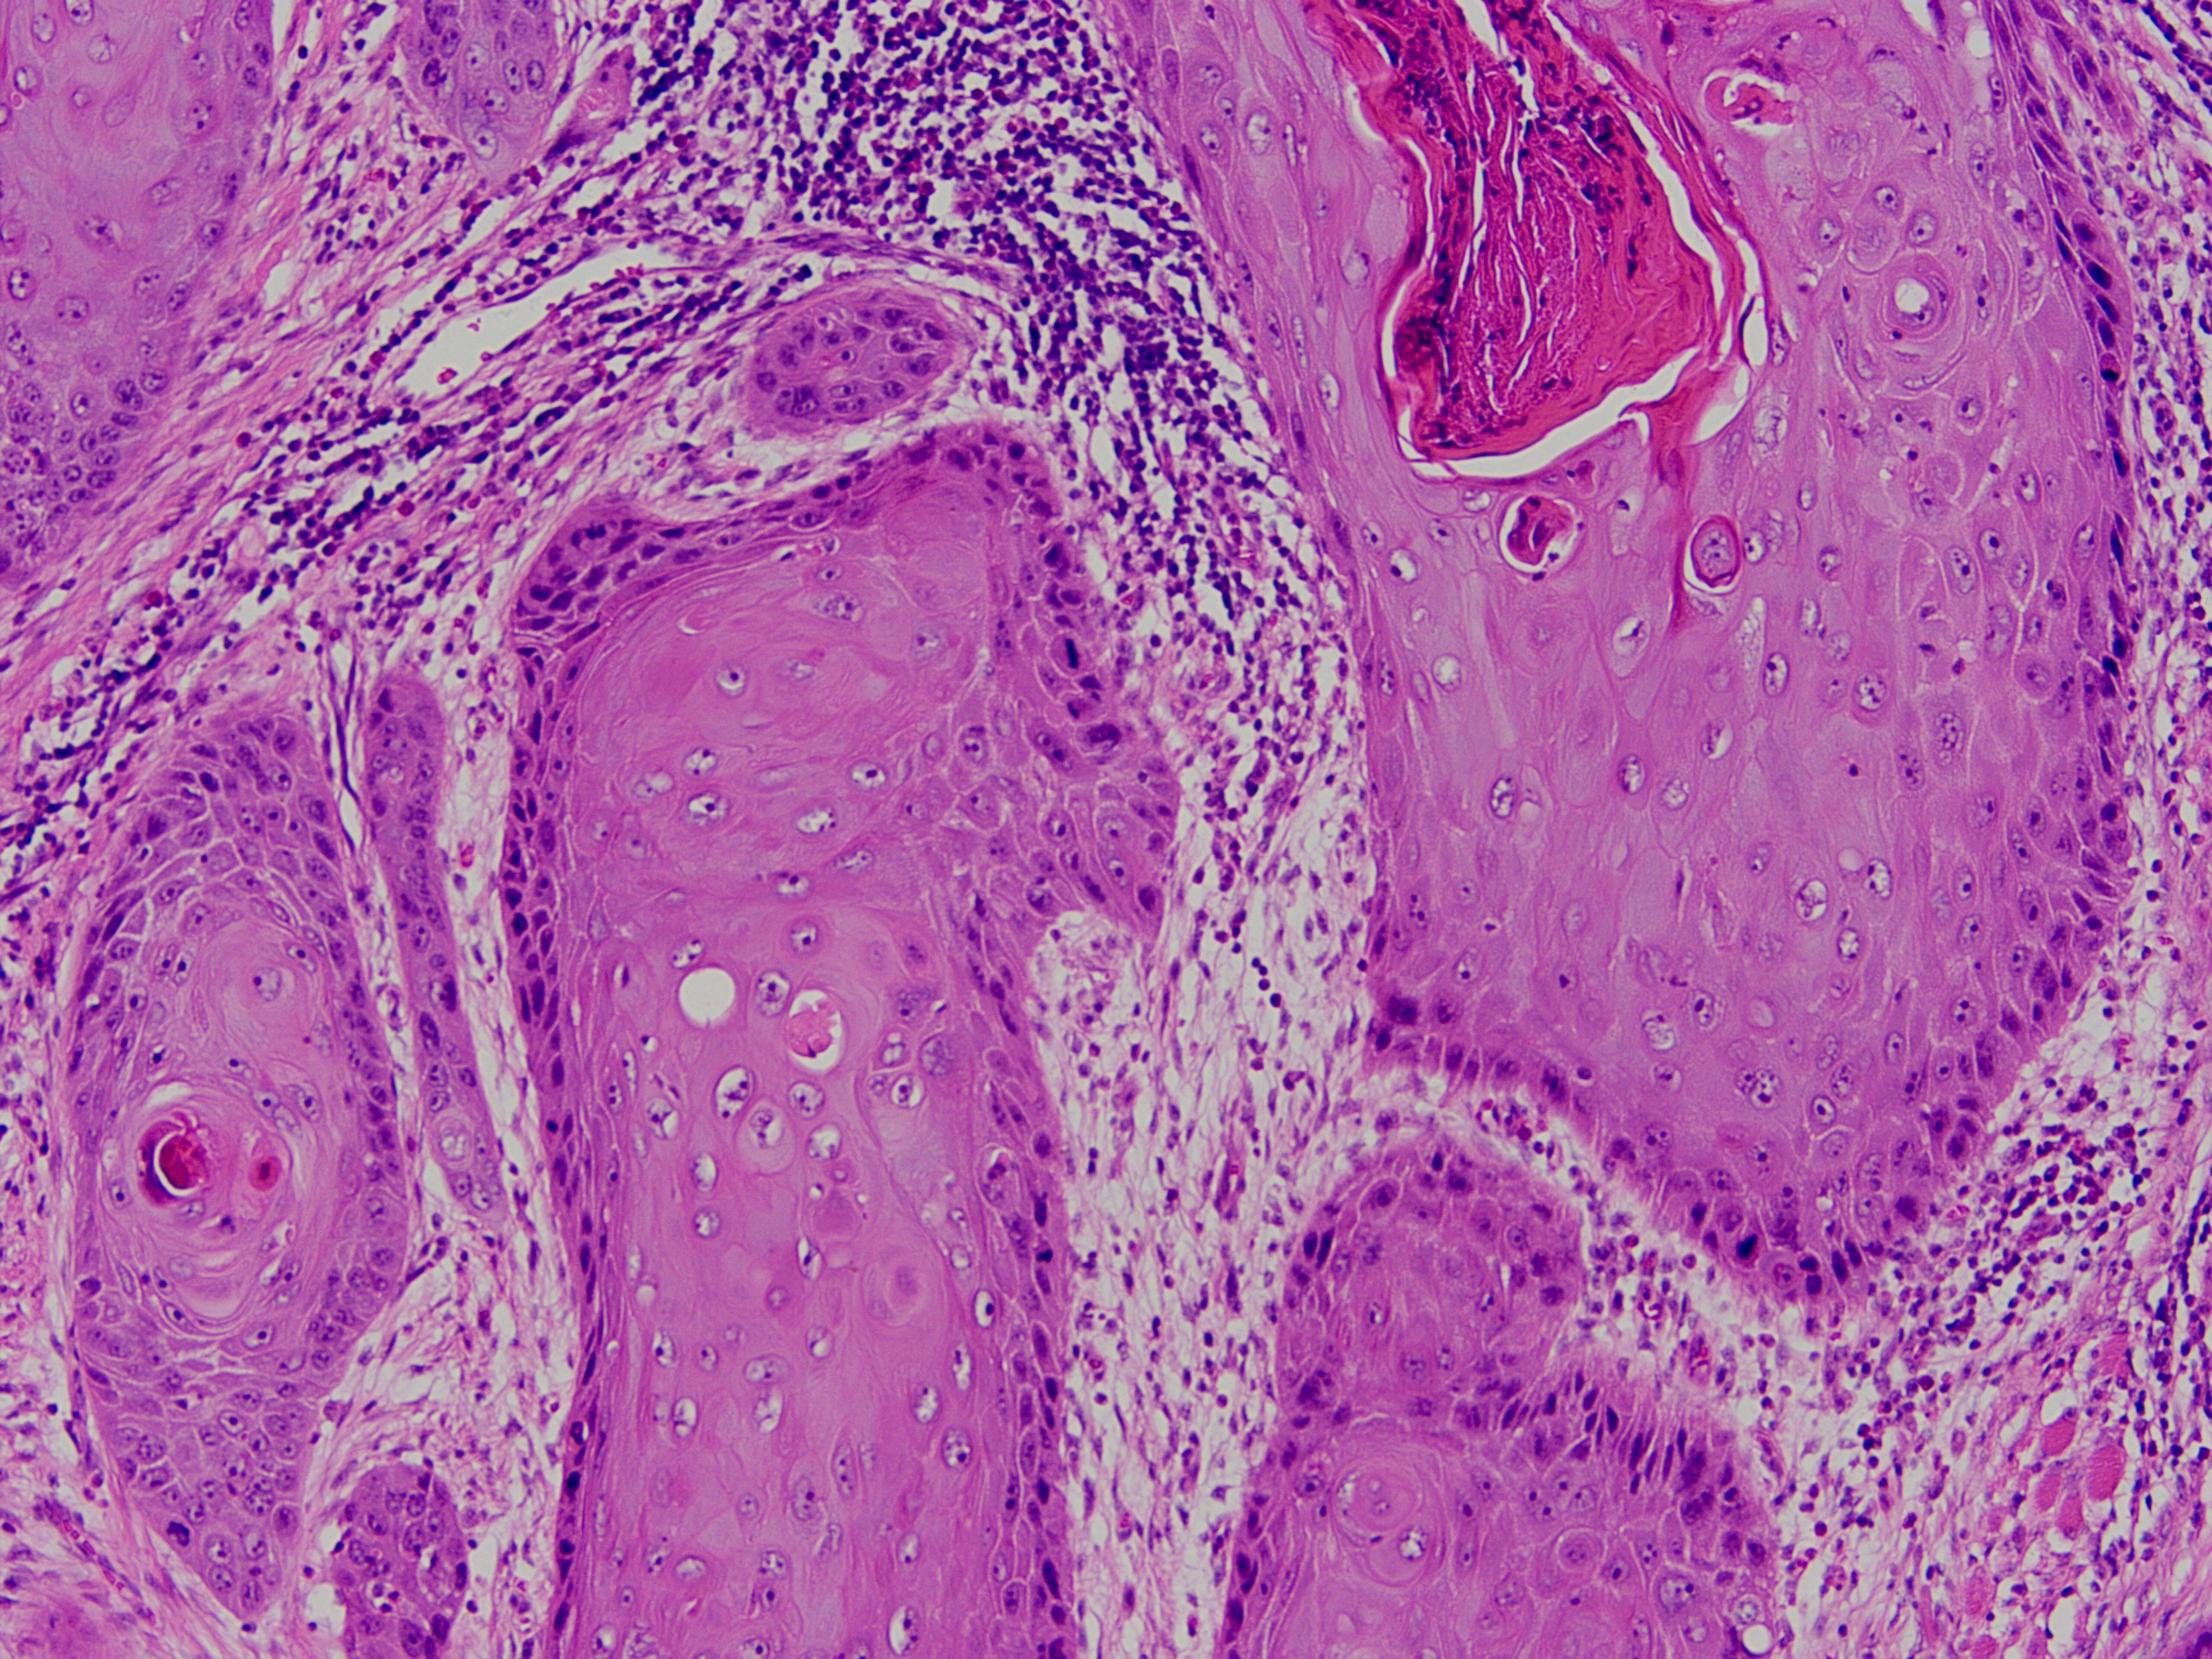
(H&E, 10x objective)
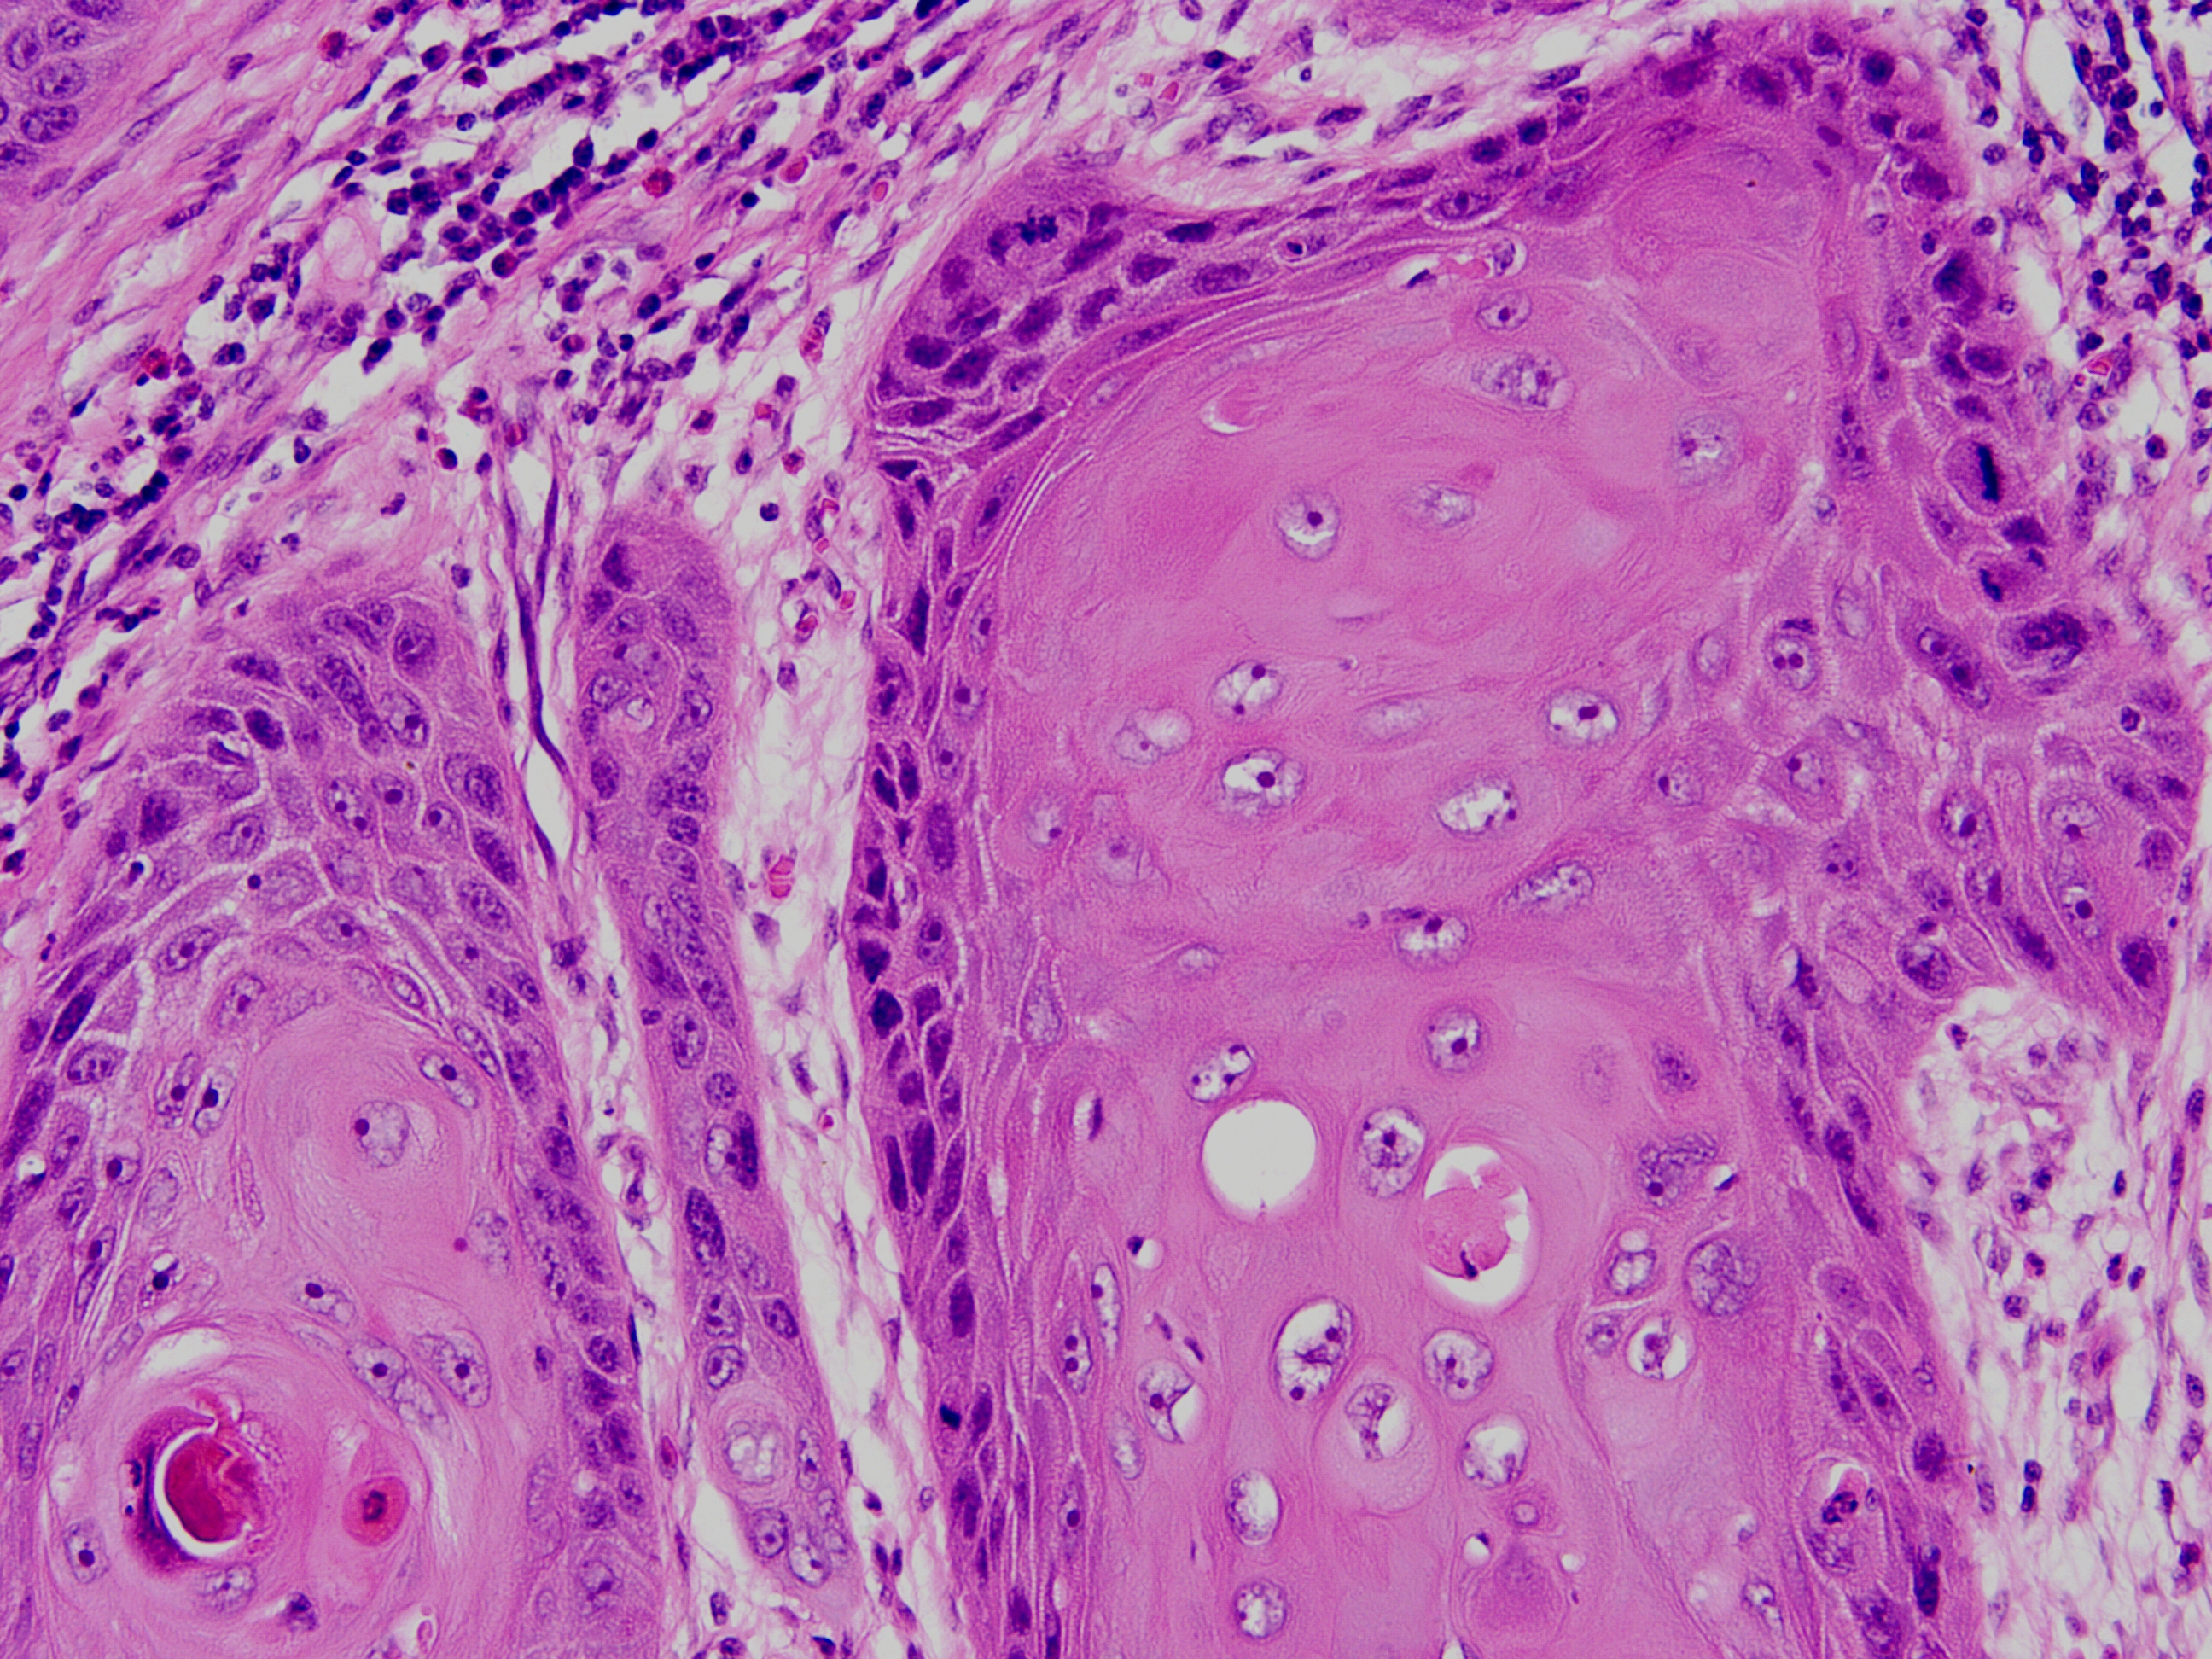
(H&E, 20x objective)
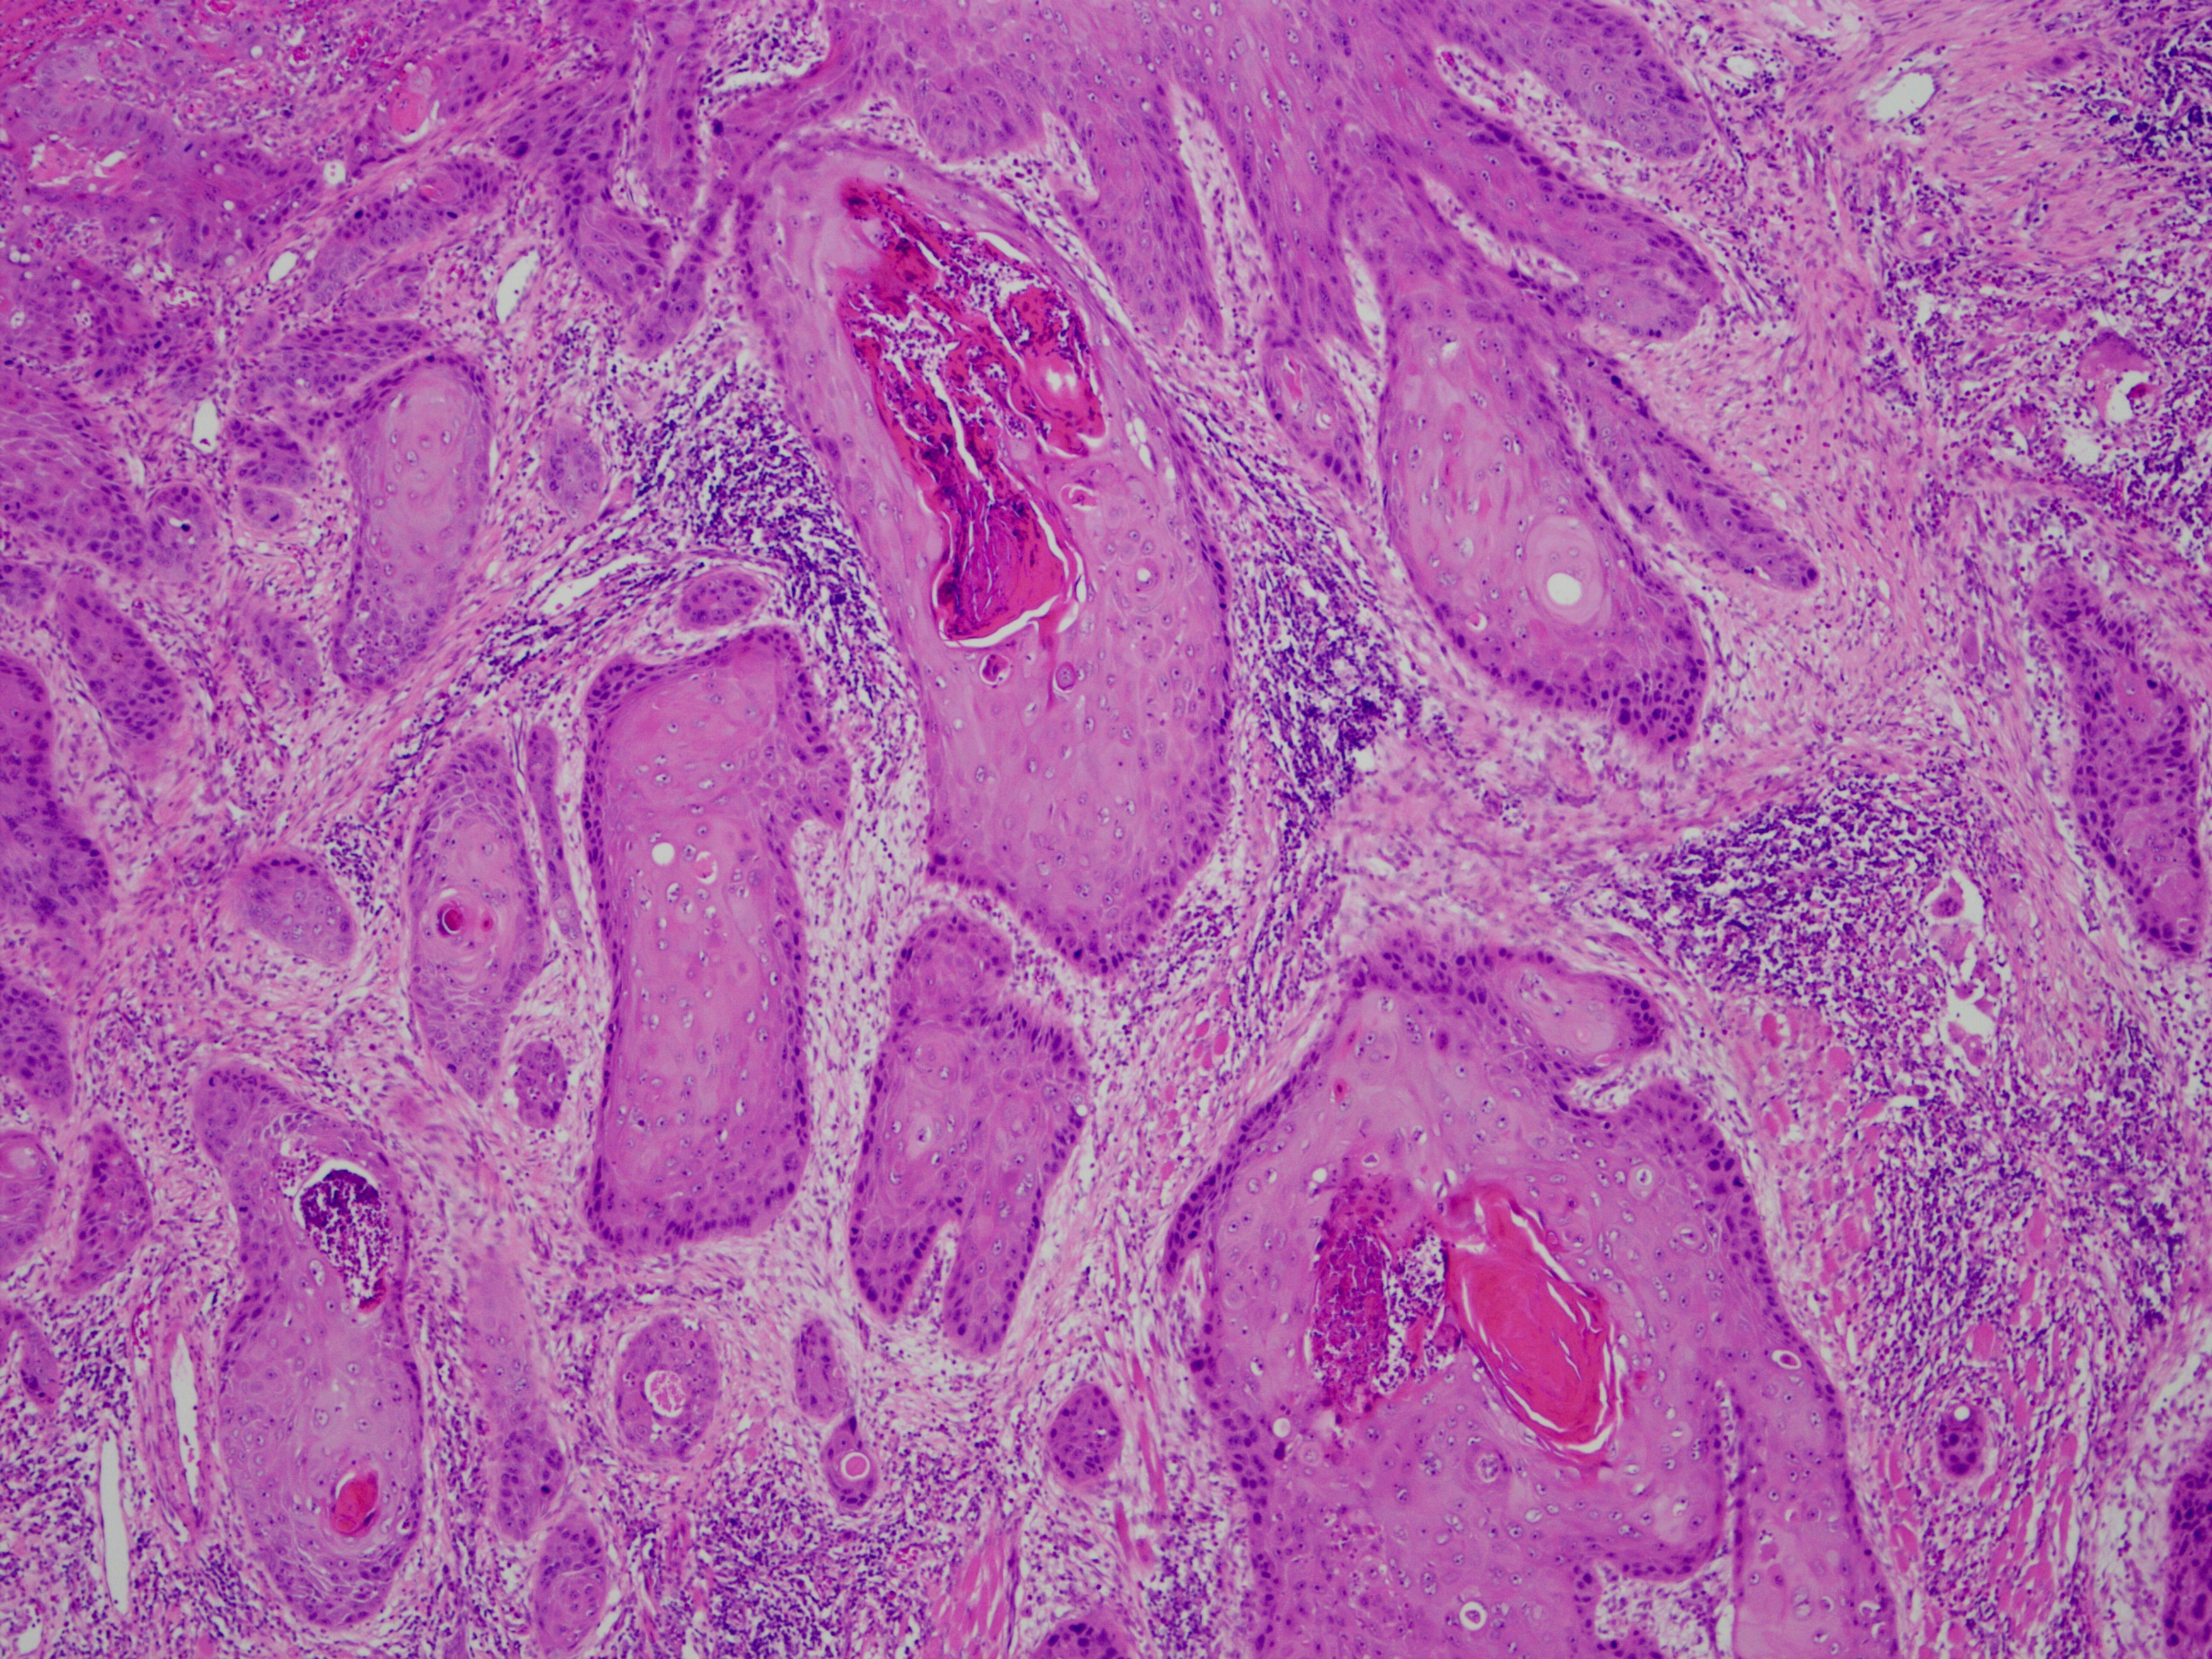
(H&E, 4x objective)
Formalin-fixed, paraffin-embedded tissue from the tongue, stained with H&E; three views of one area from the core of the tumor.
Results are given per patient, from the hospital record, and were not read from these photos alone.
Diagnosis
Squamous cell carcinoma, moderately differentiated.
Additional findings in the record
The record shows no perineural invasion (PNI), vascular invasion or regional lymph node metastasis. The record gives the resection margin as negative.